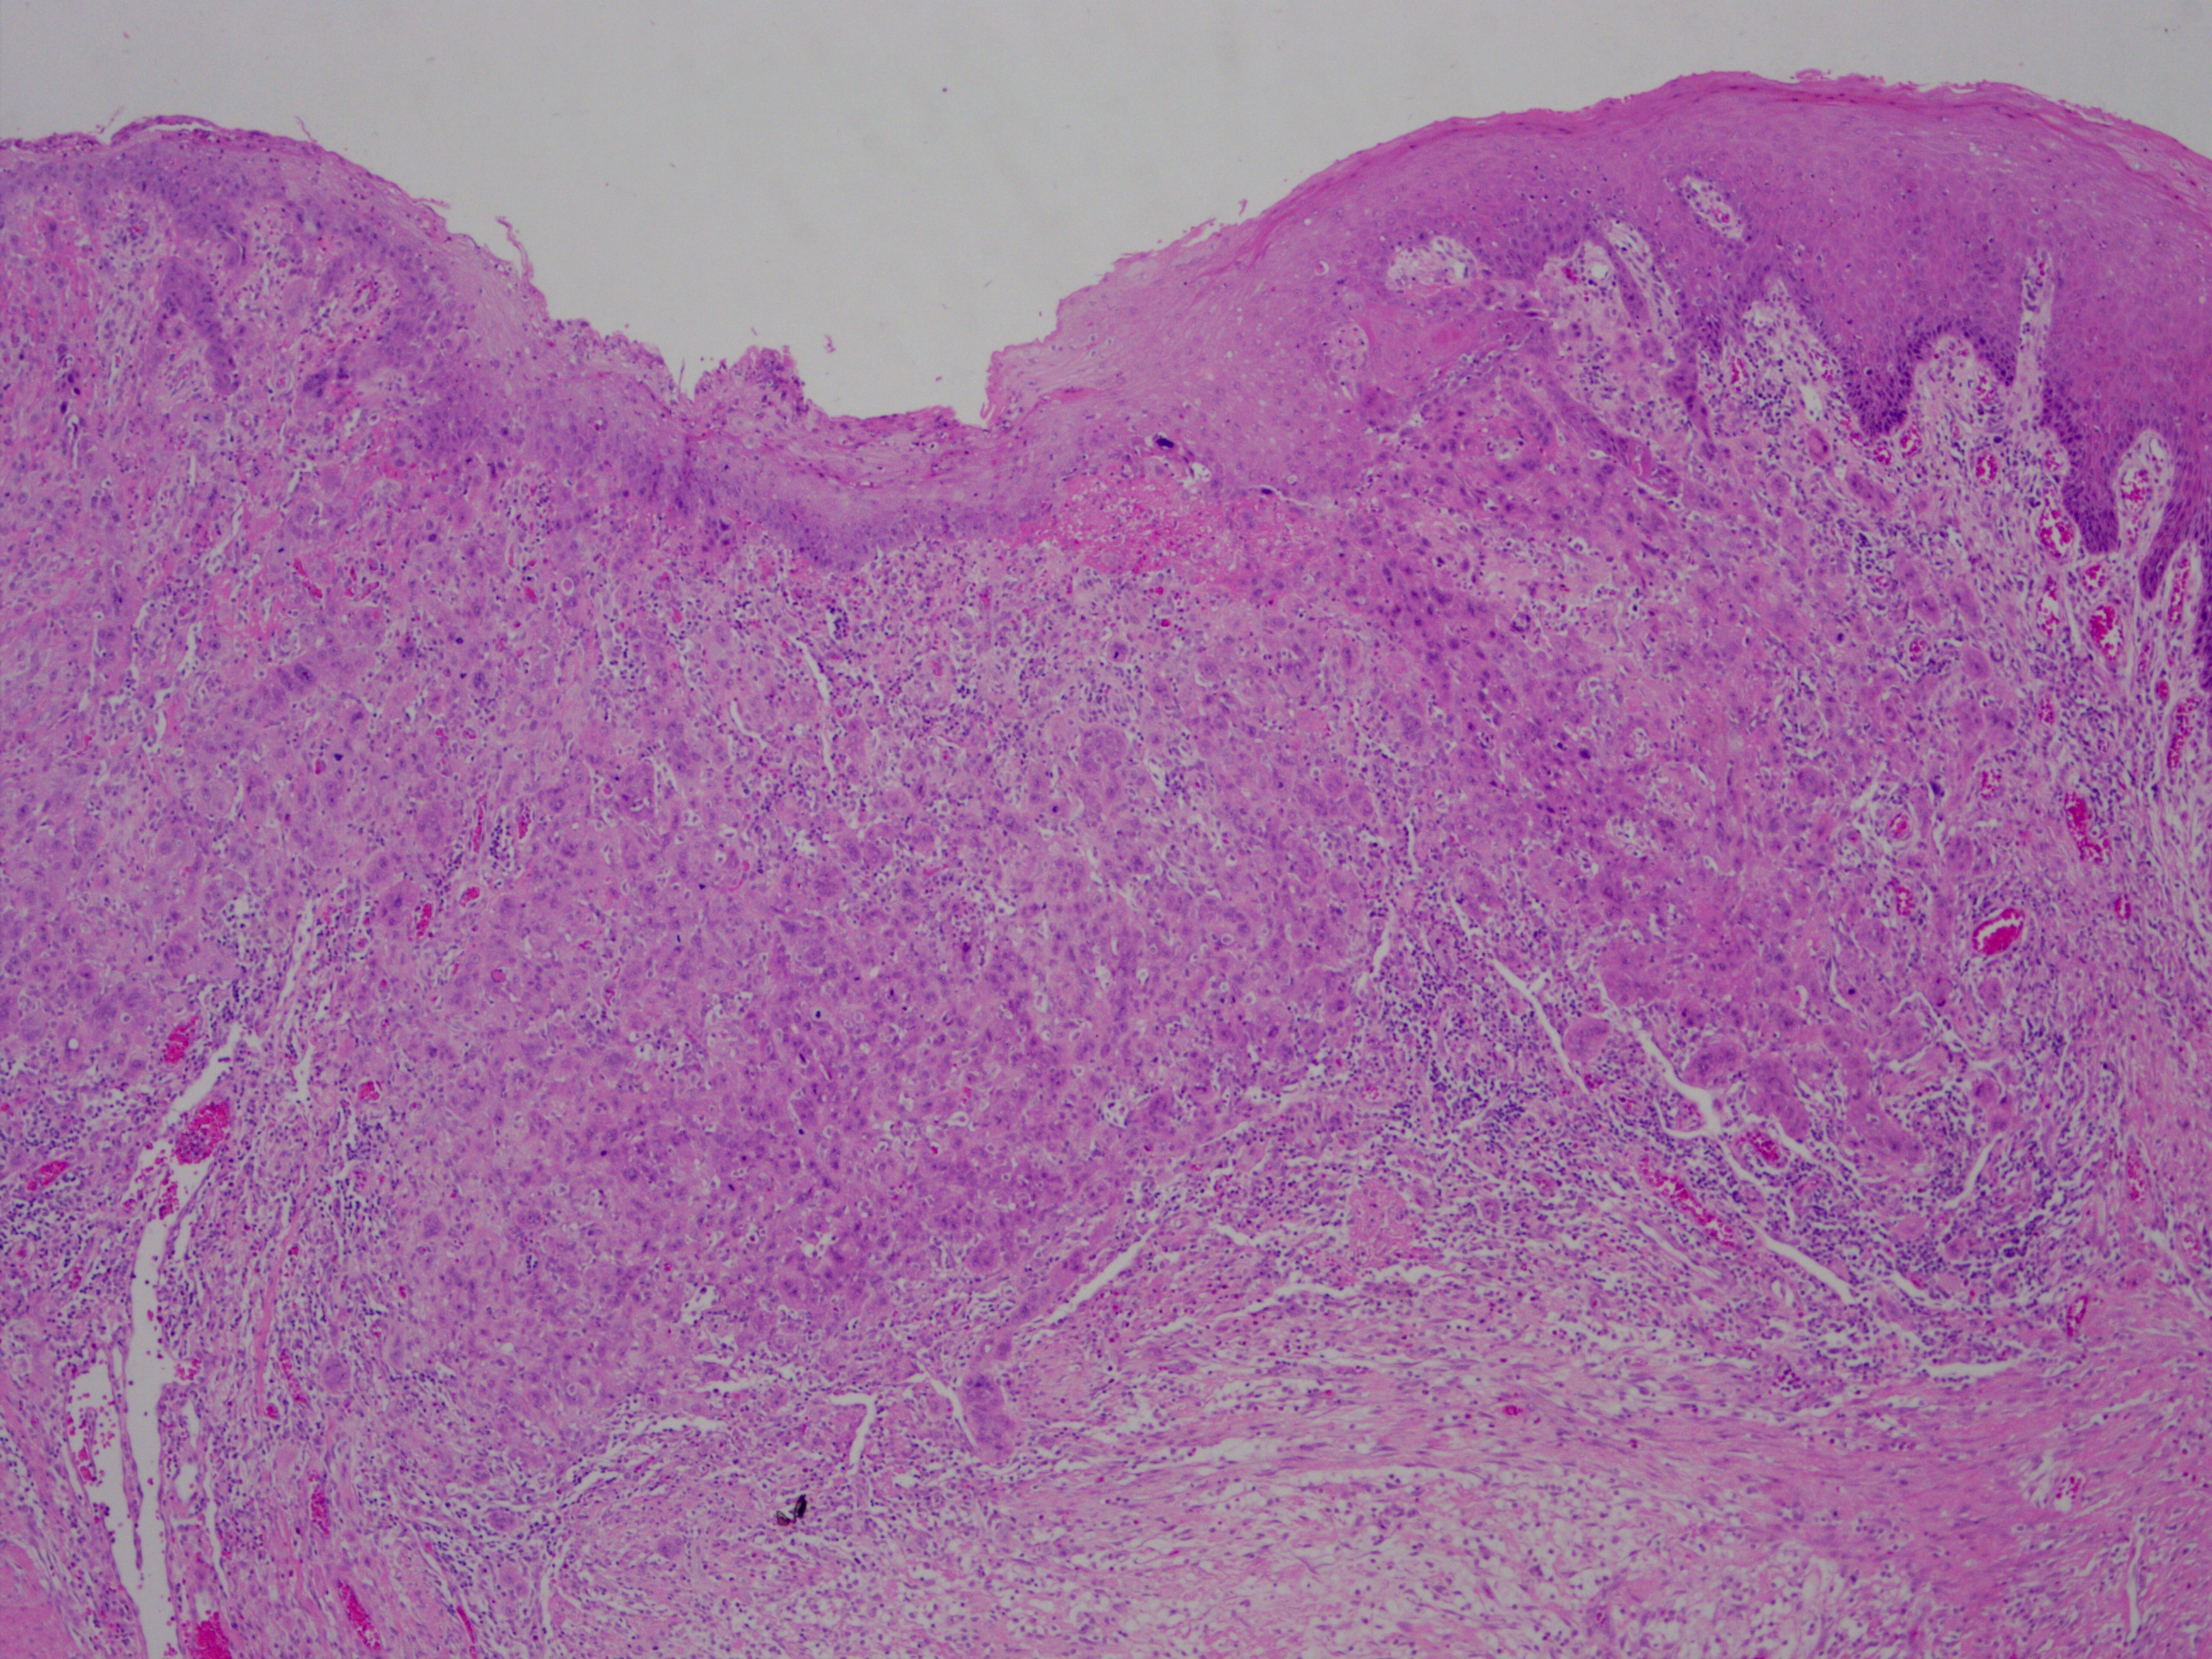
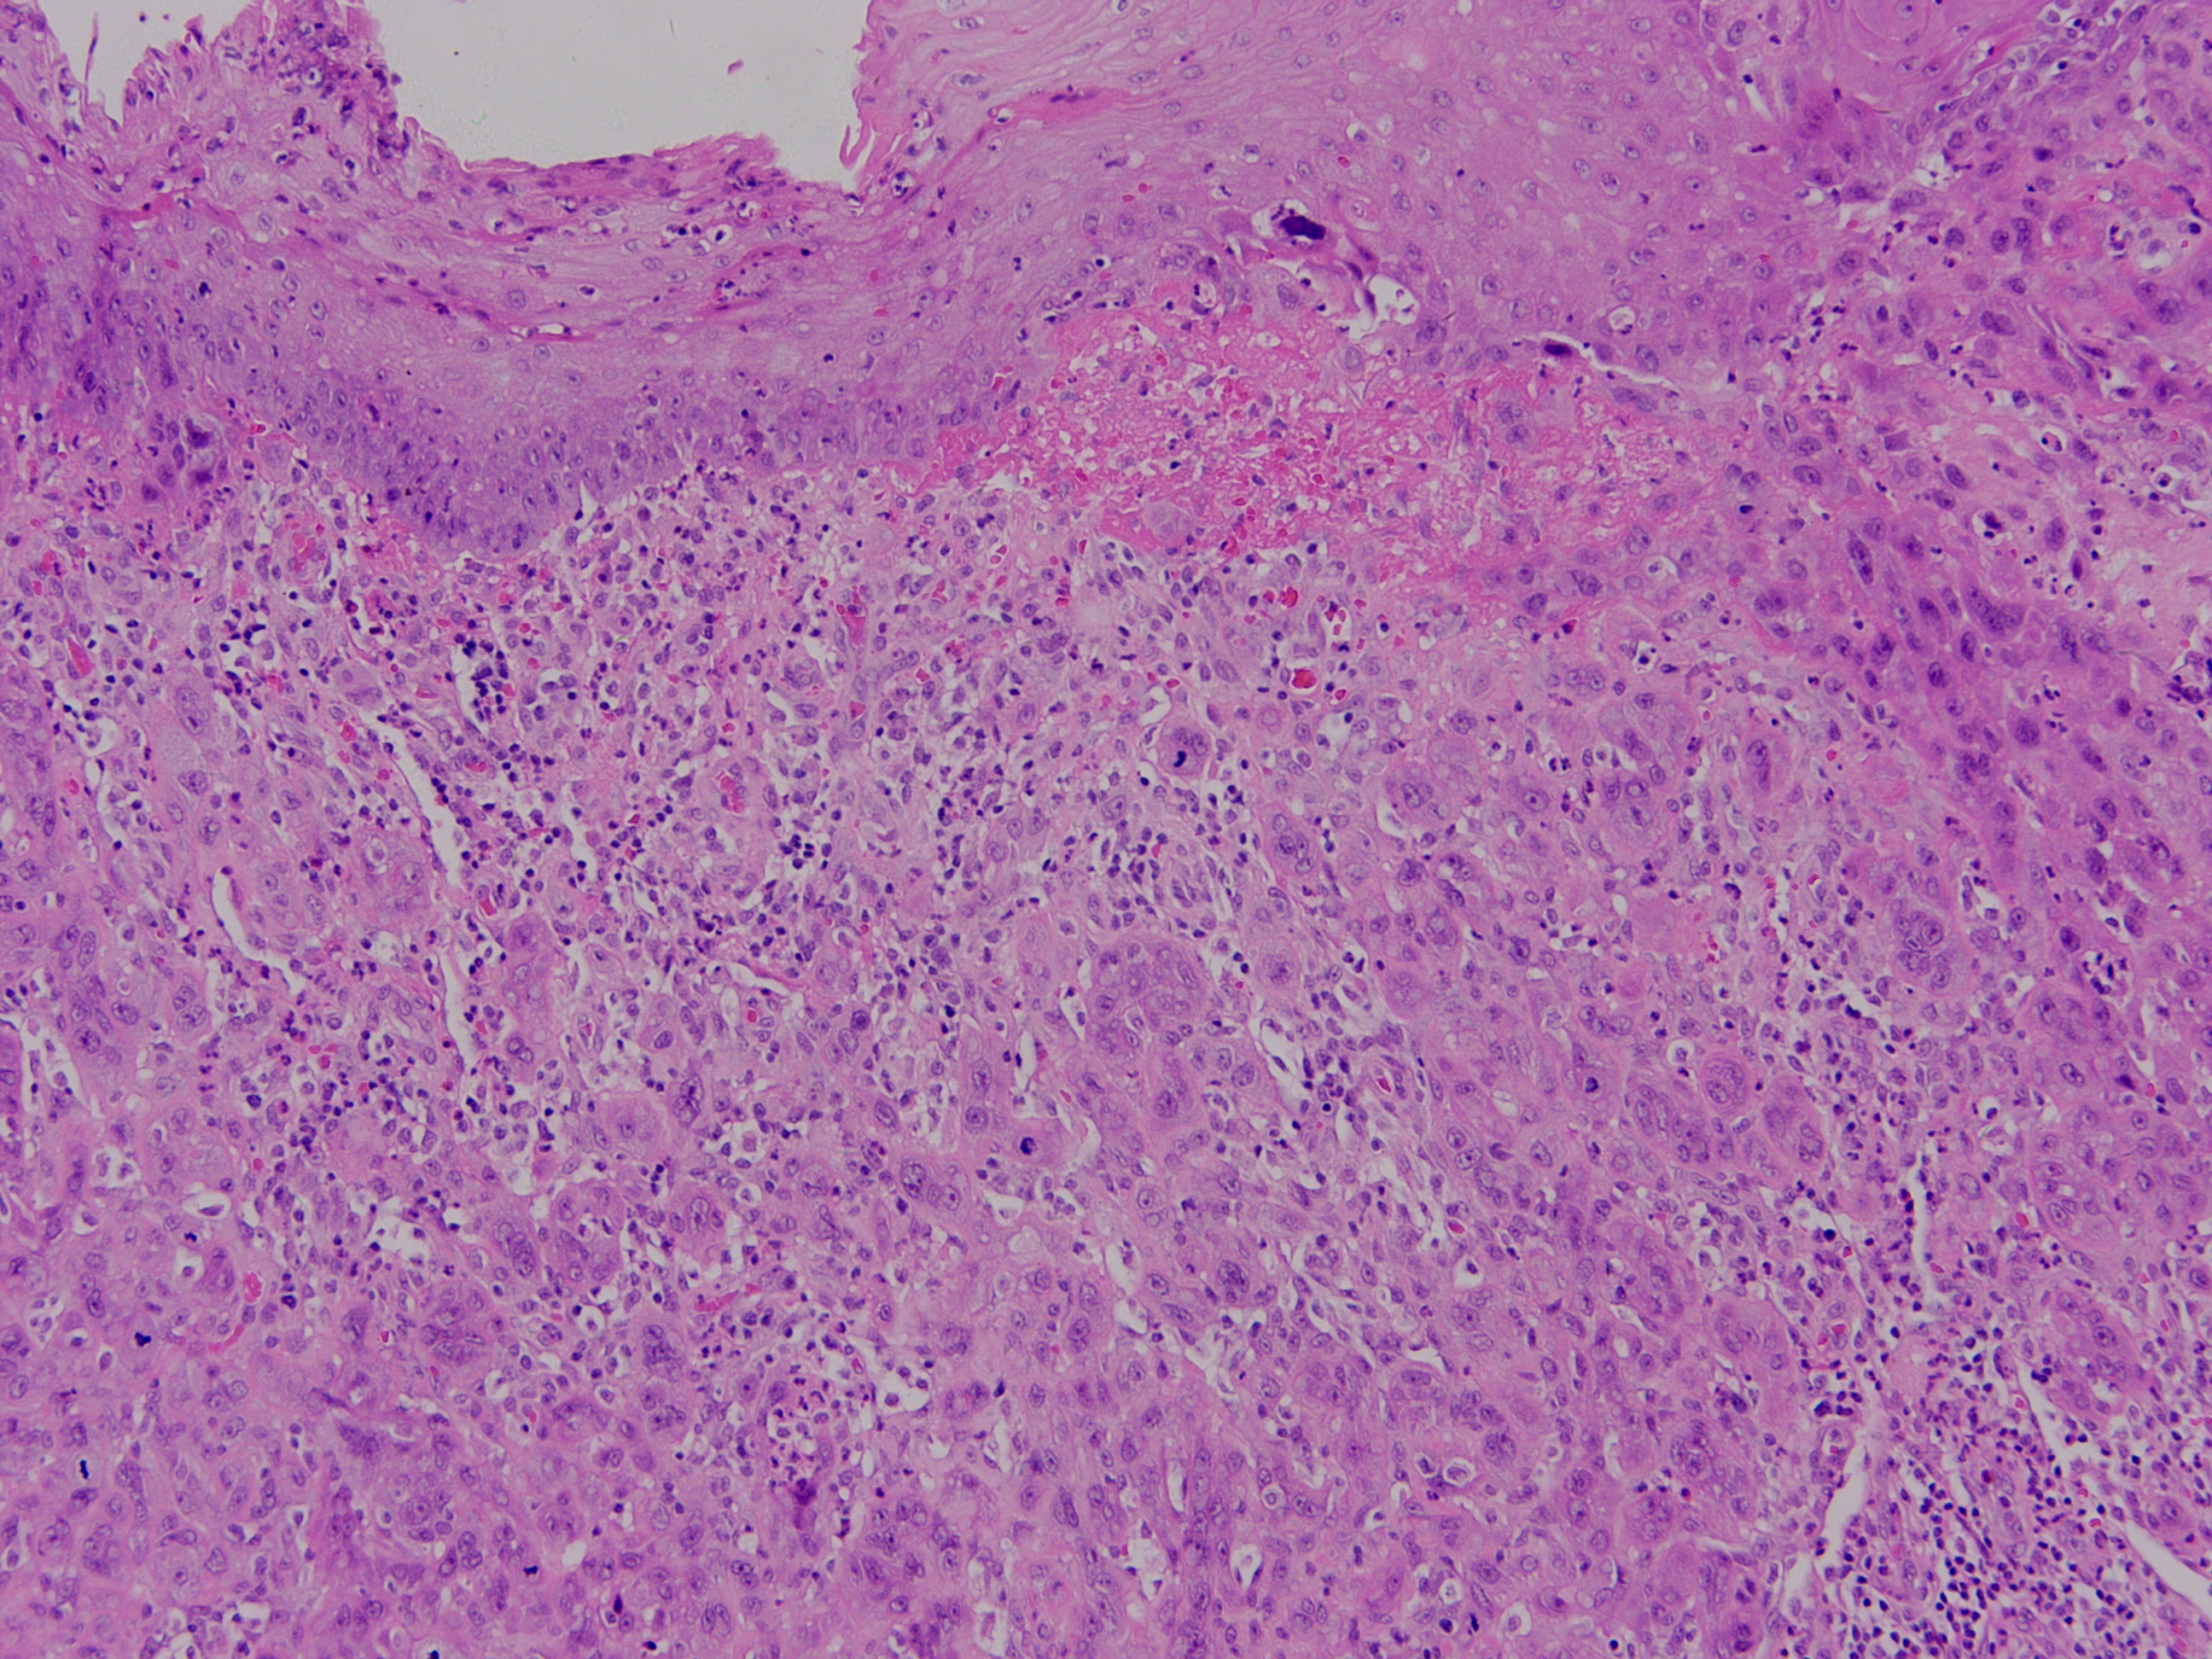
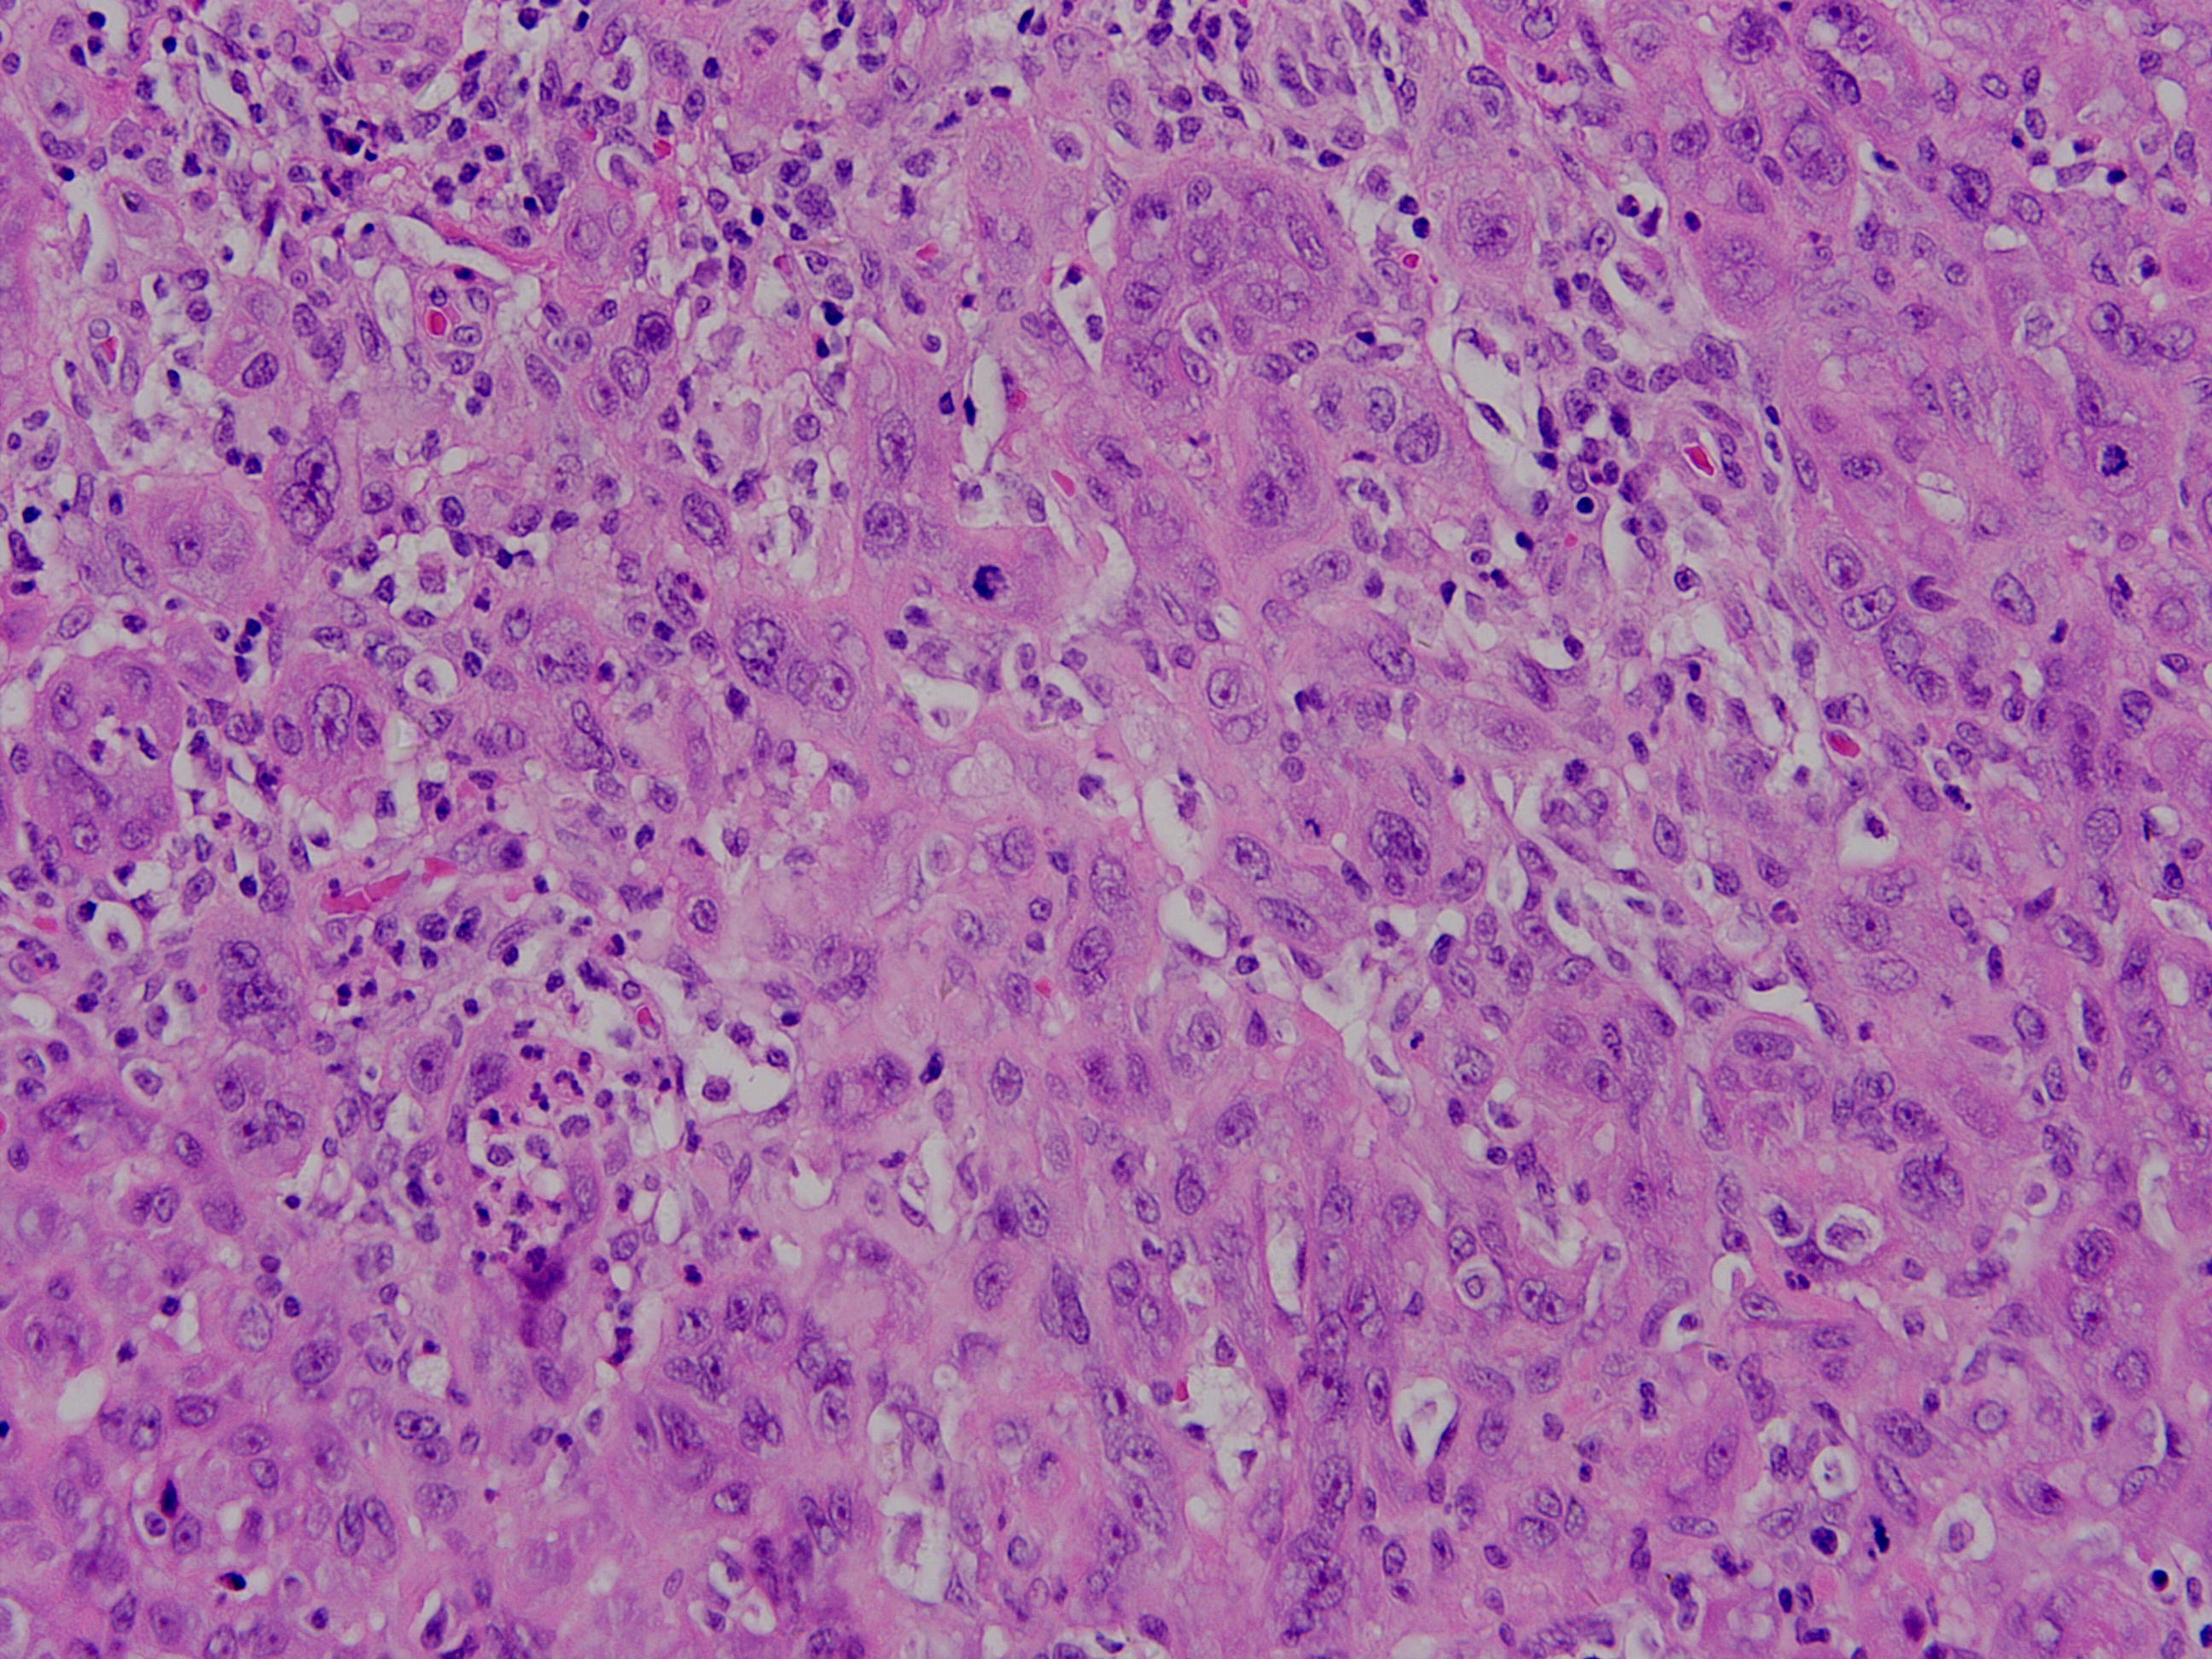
Light microscopy, hematoxylin and eosin stain, tissue from the inner cheek. In view is the tumor at total magnifications of 40×, 100× and 200×, in that order.
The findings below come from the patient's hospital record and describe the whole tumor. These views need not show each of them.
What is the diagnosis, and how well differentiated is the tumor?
Oral squamous cell carcinoma, moderately differentiated.
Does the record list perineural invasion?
No.
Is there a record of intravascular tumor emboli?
No.
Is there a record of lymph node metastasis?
No.
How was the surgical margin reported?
Clear of tumor.